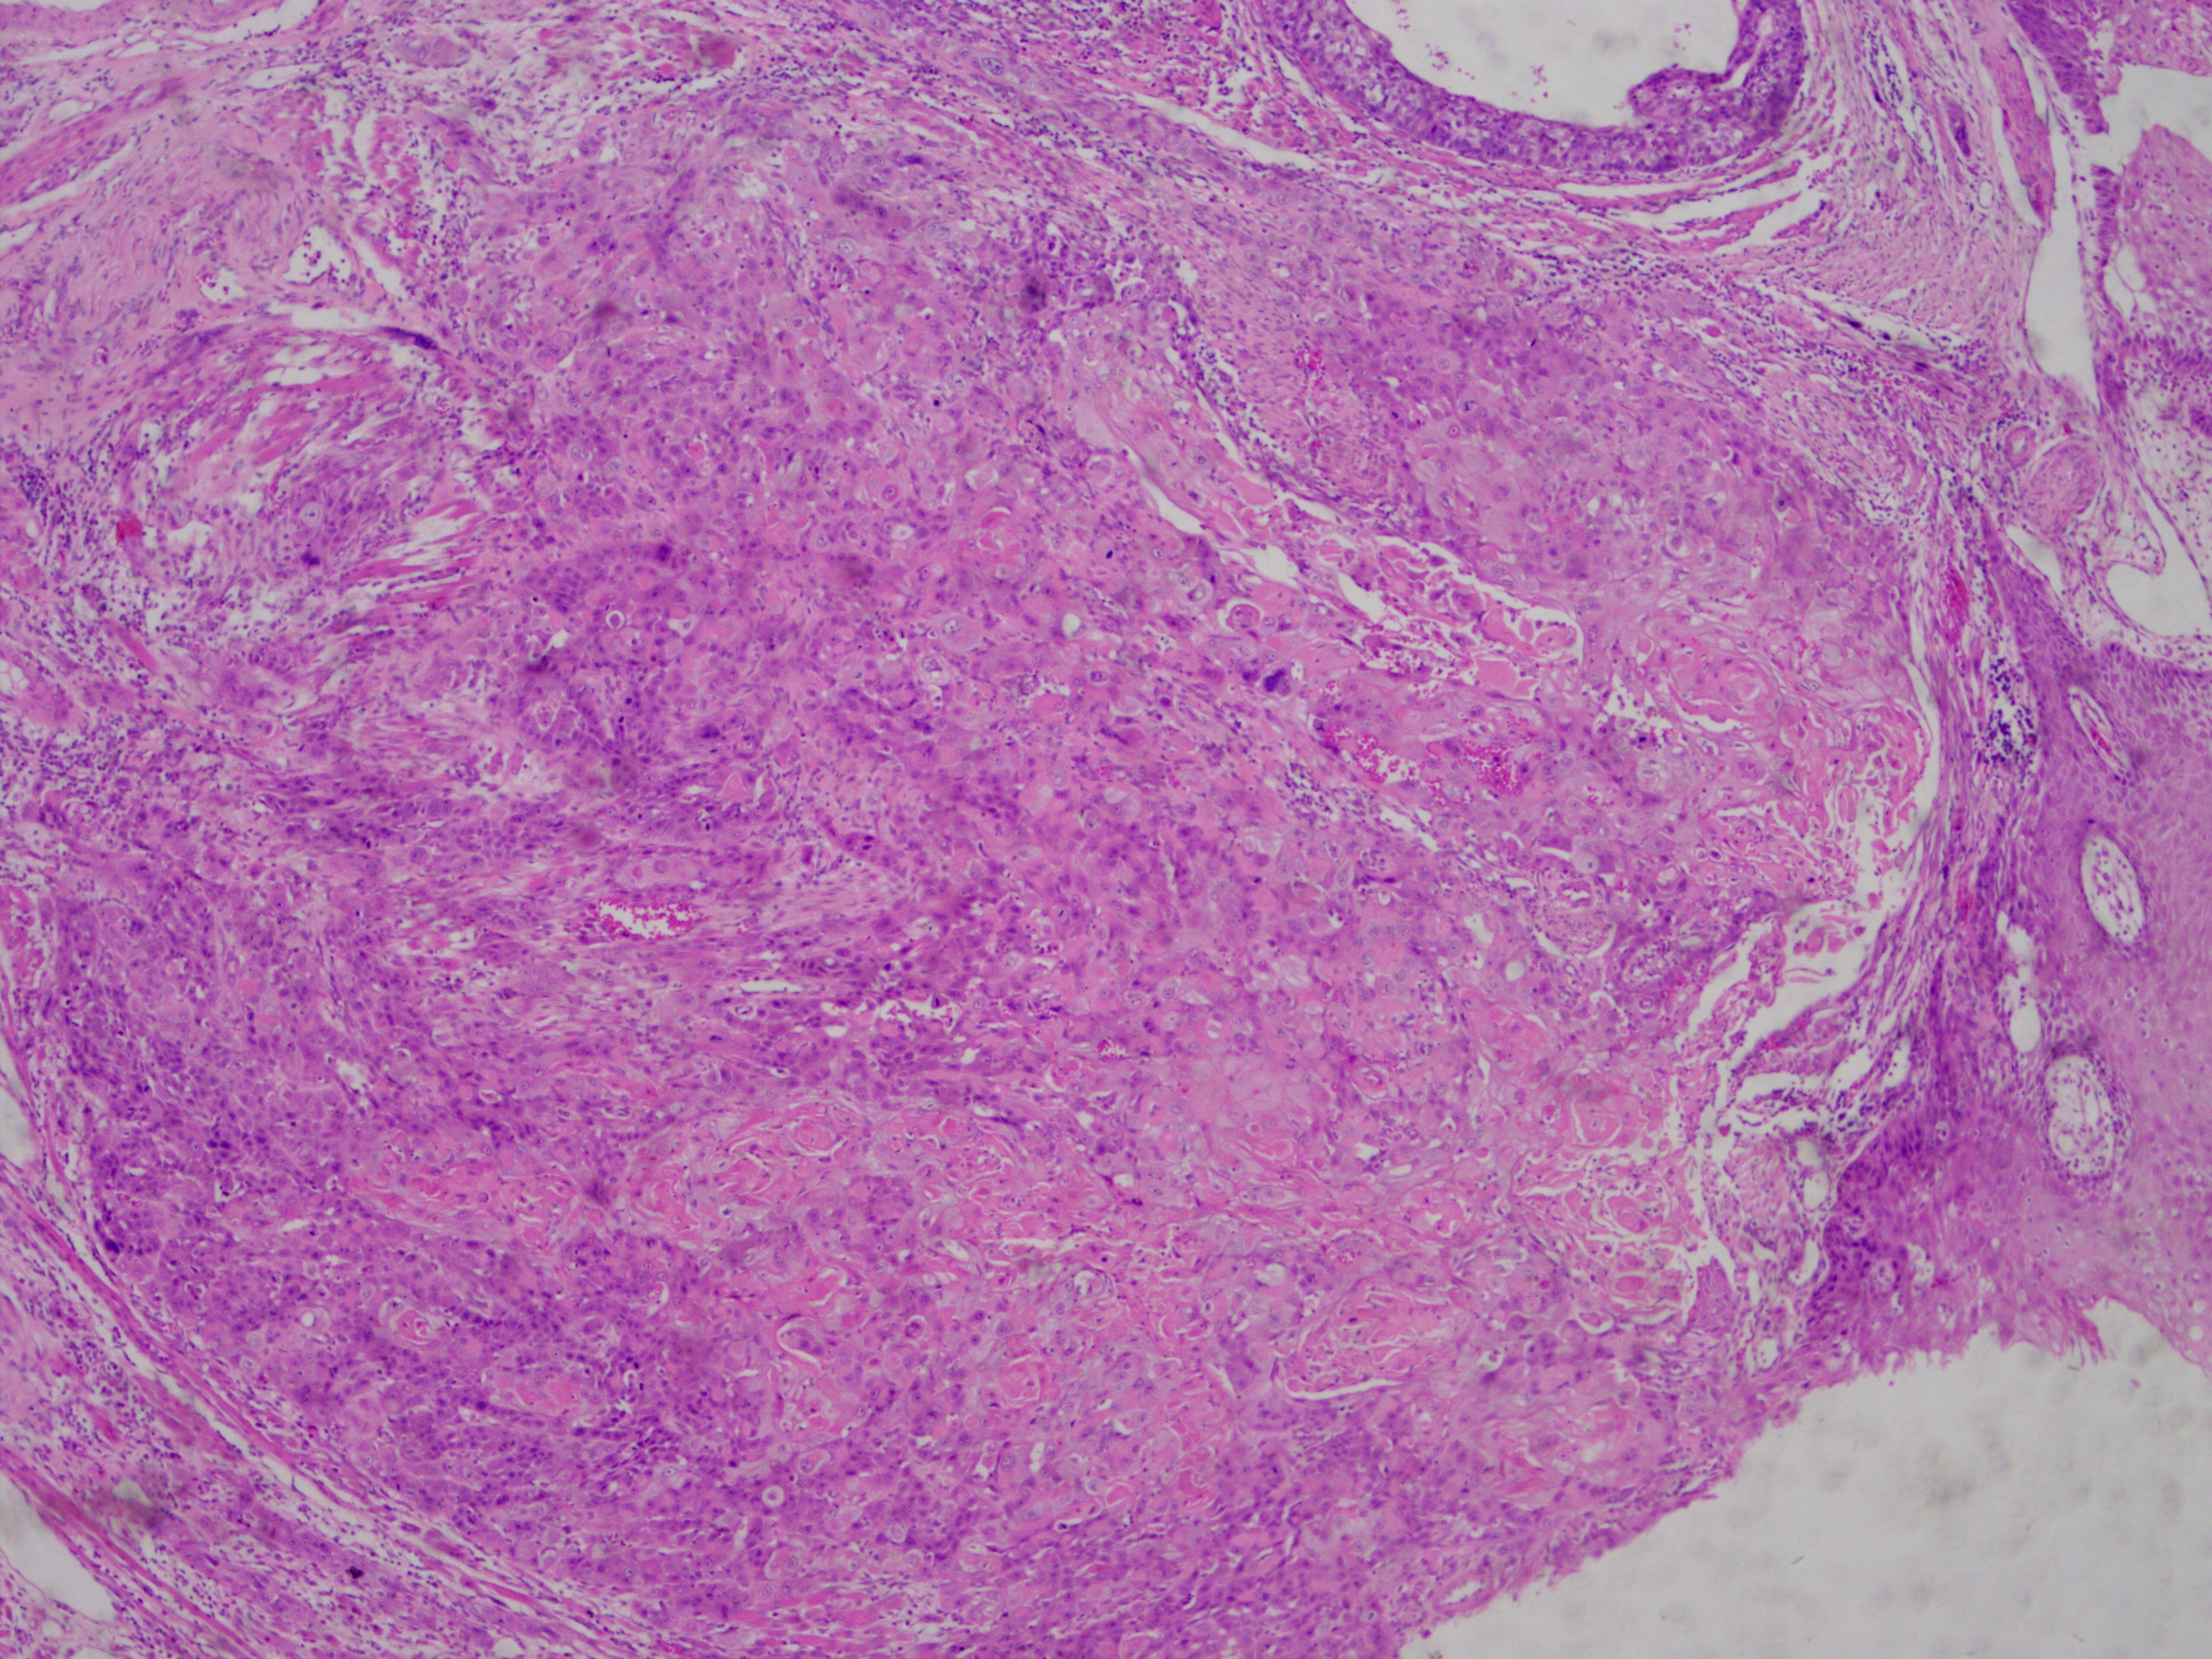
(H&E, 4x objective)
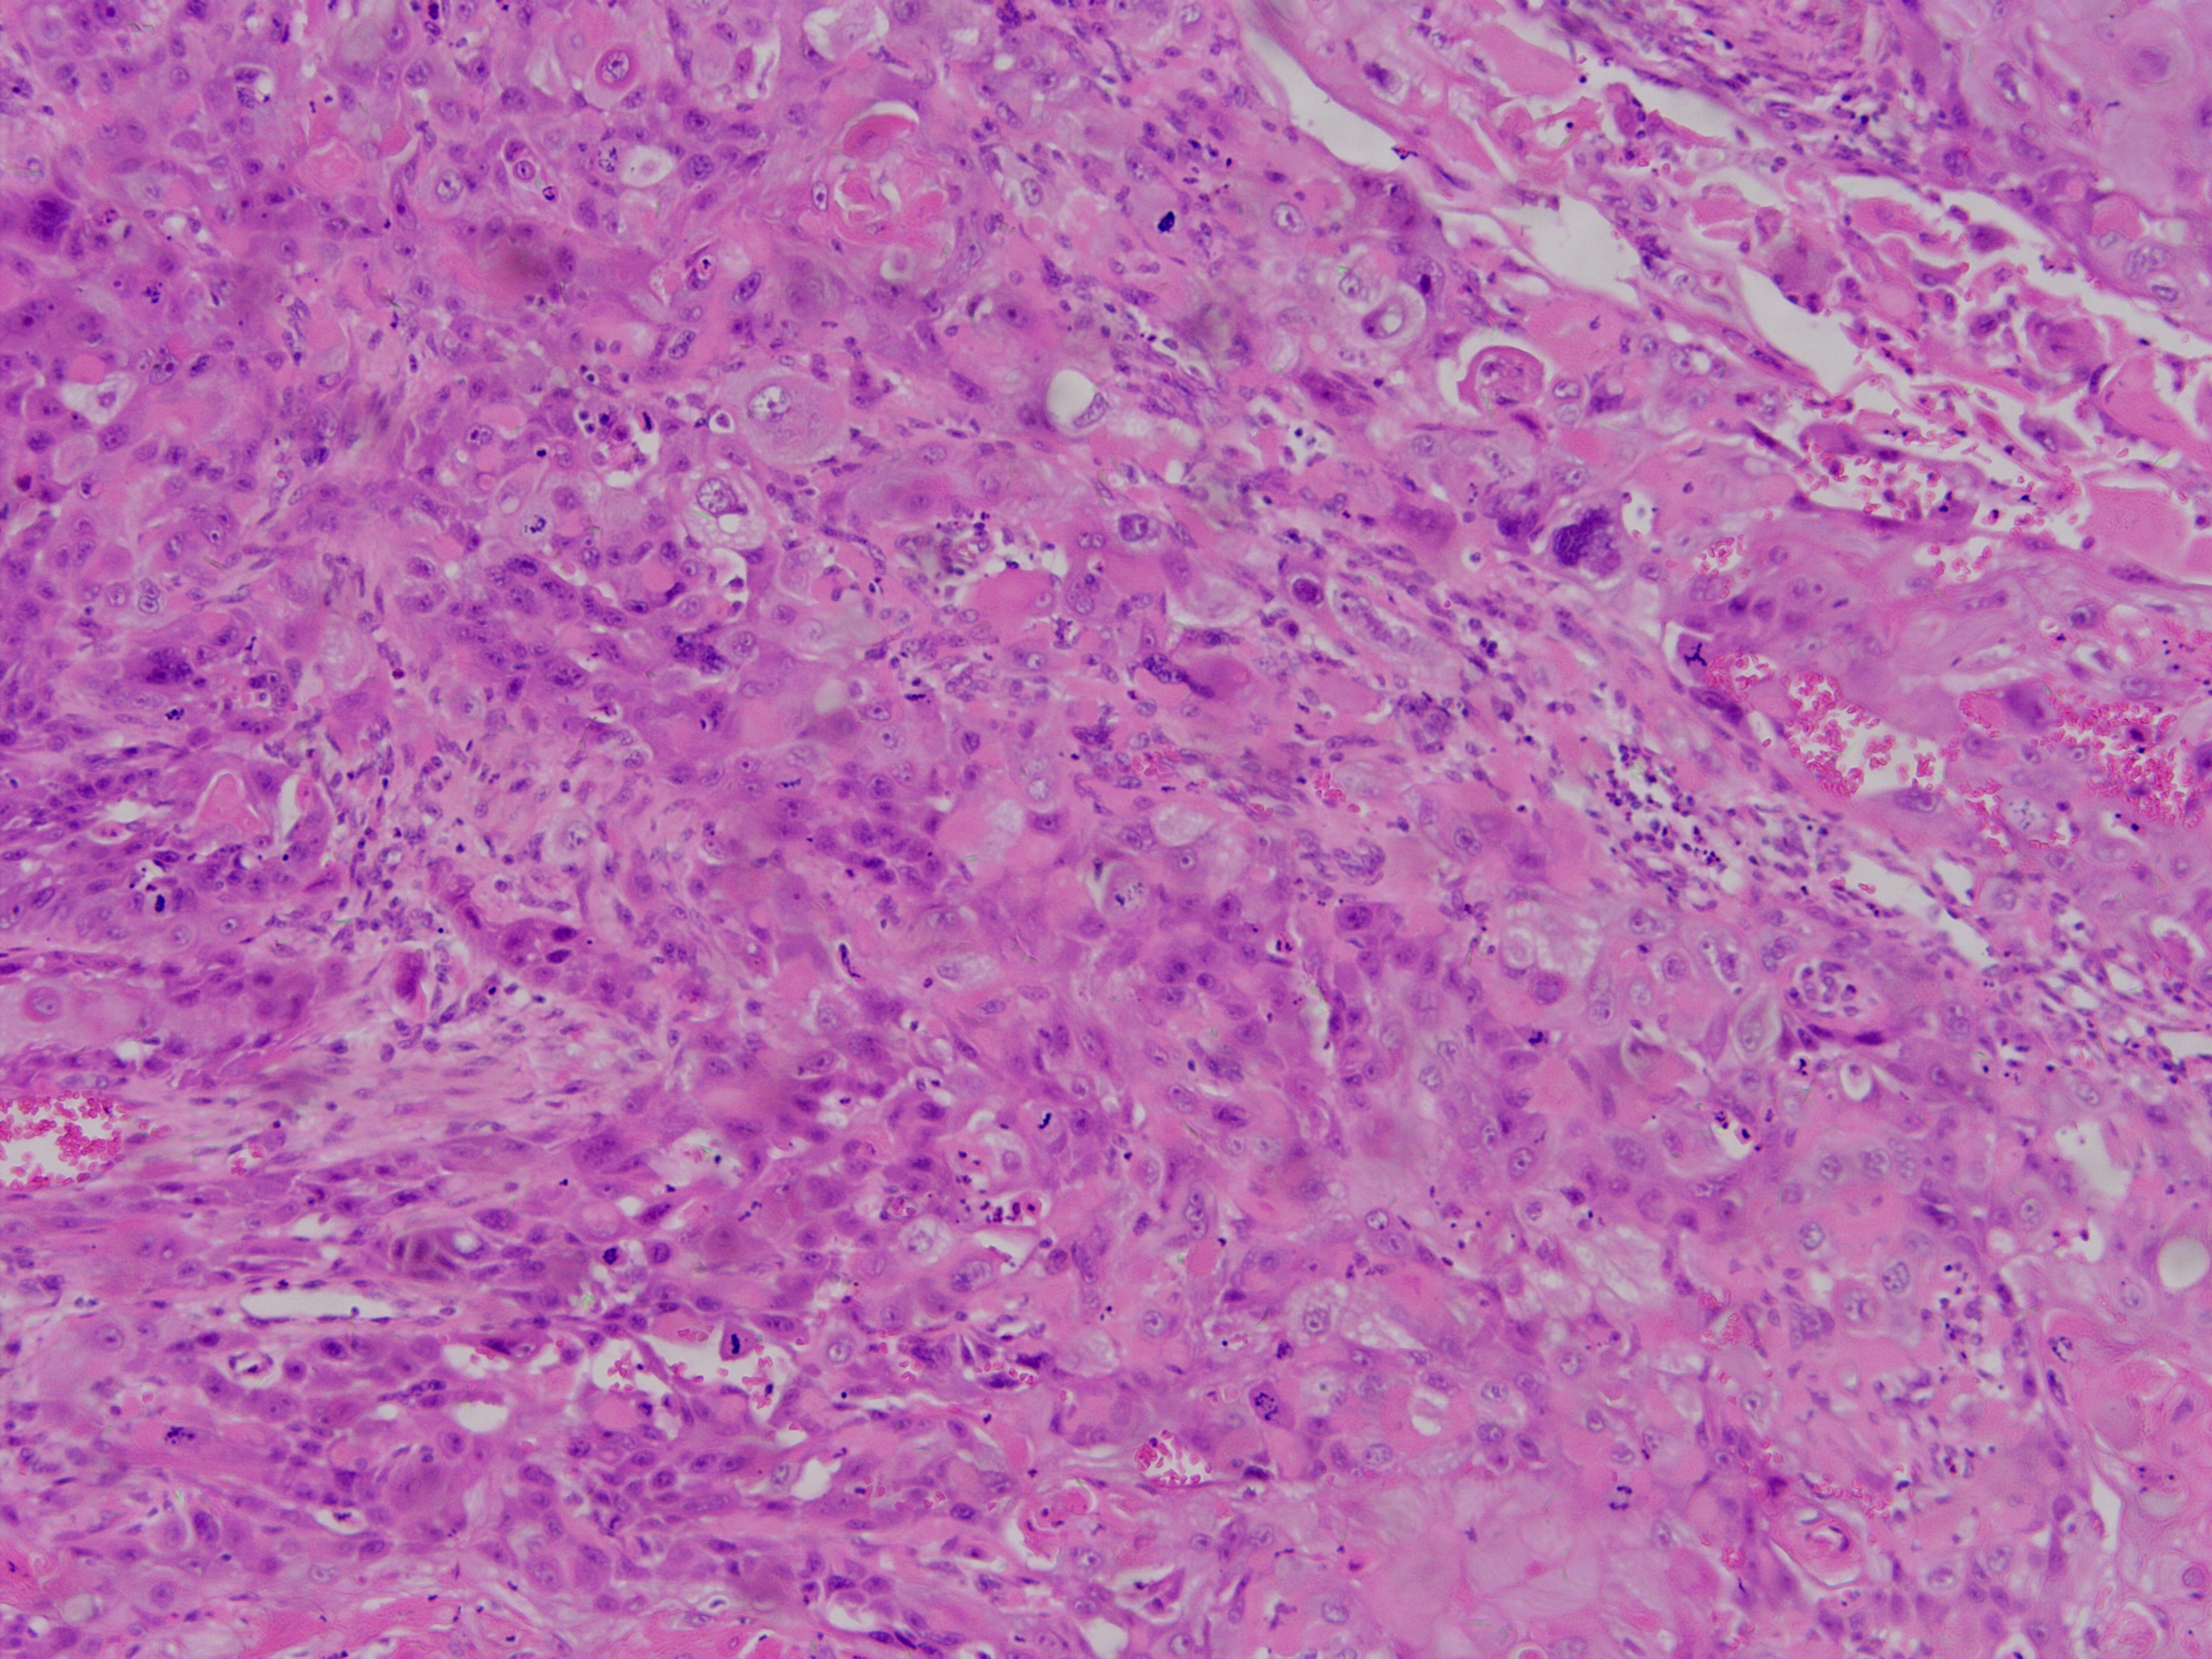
(H&E, 10x objective)
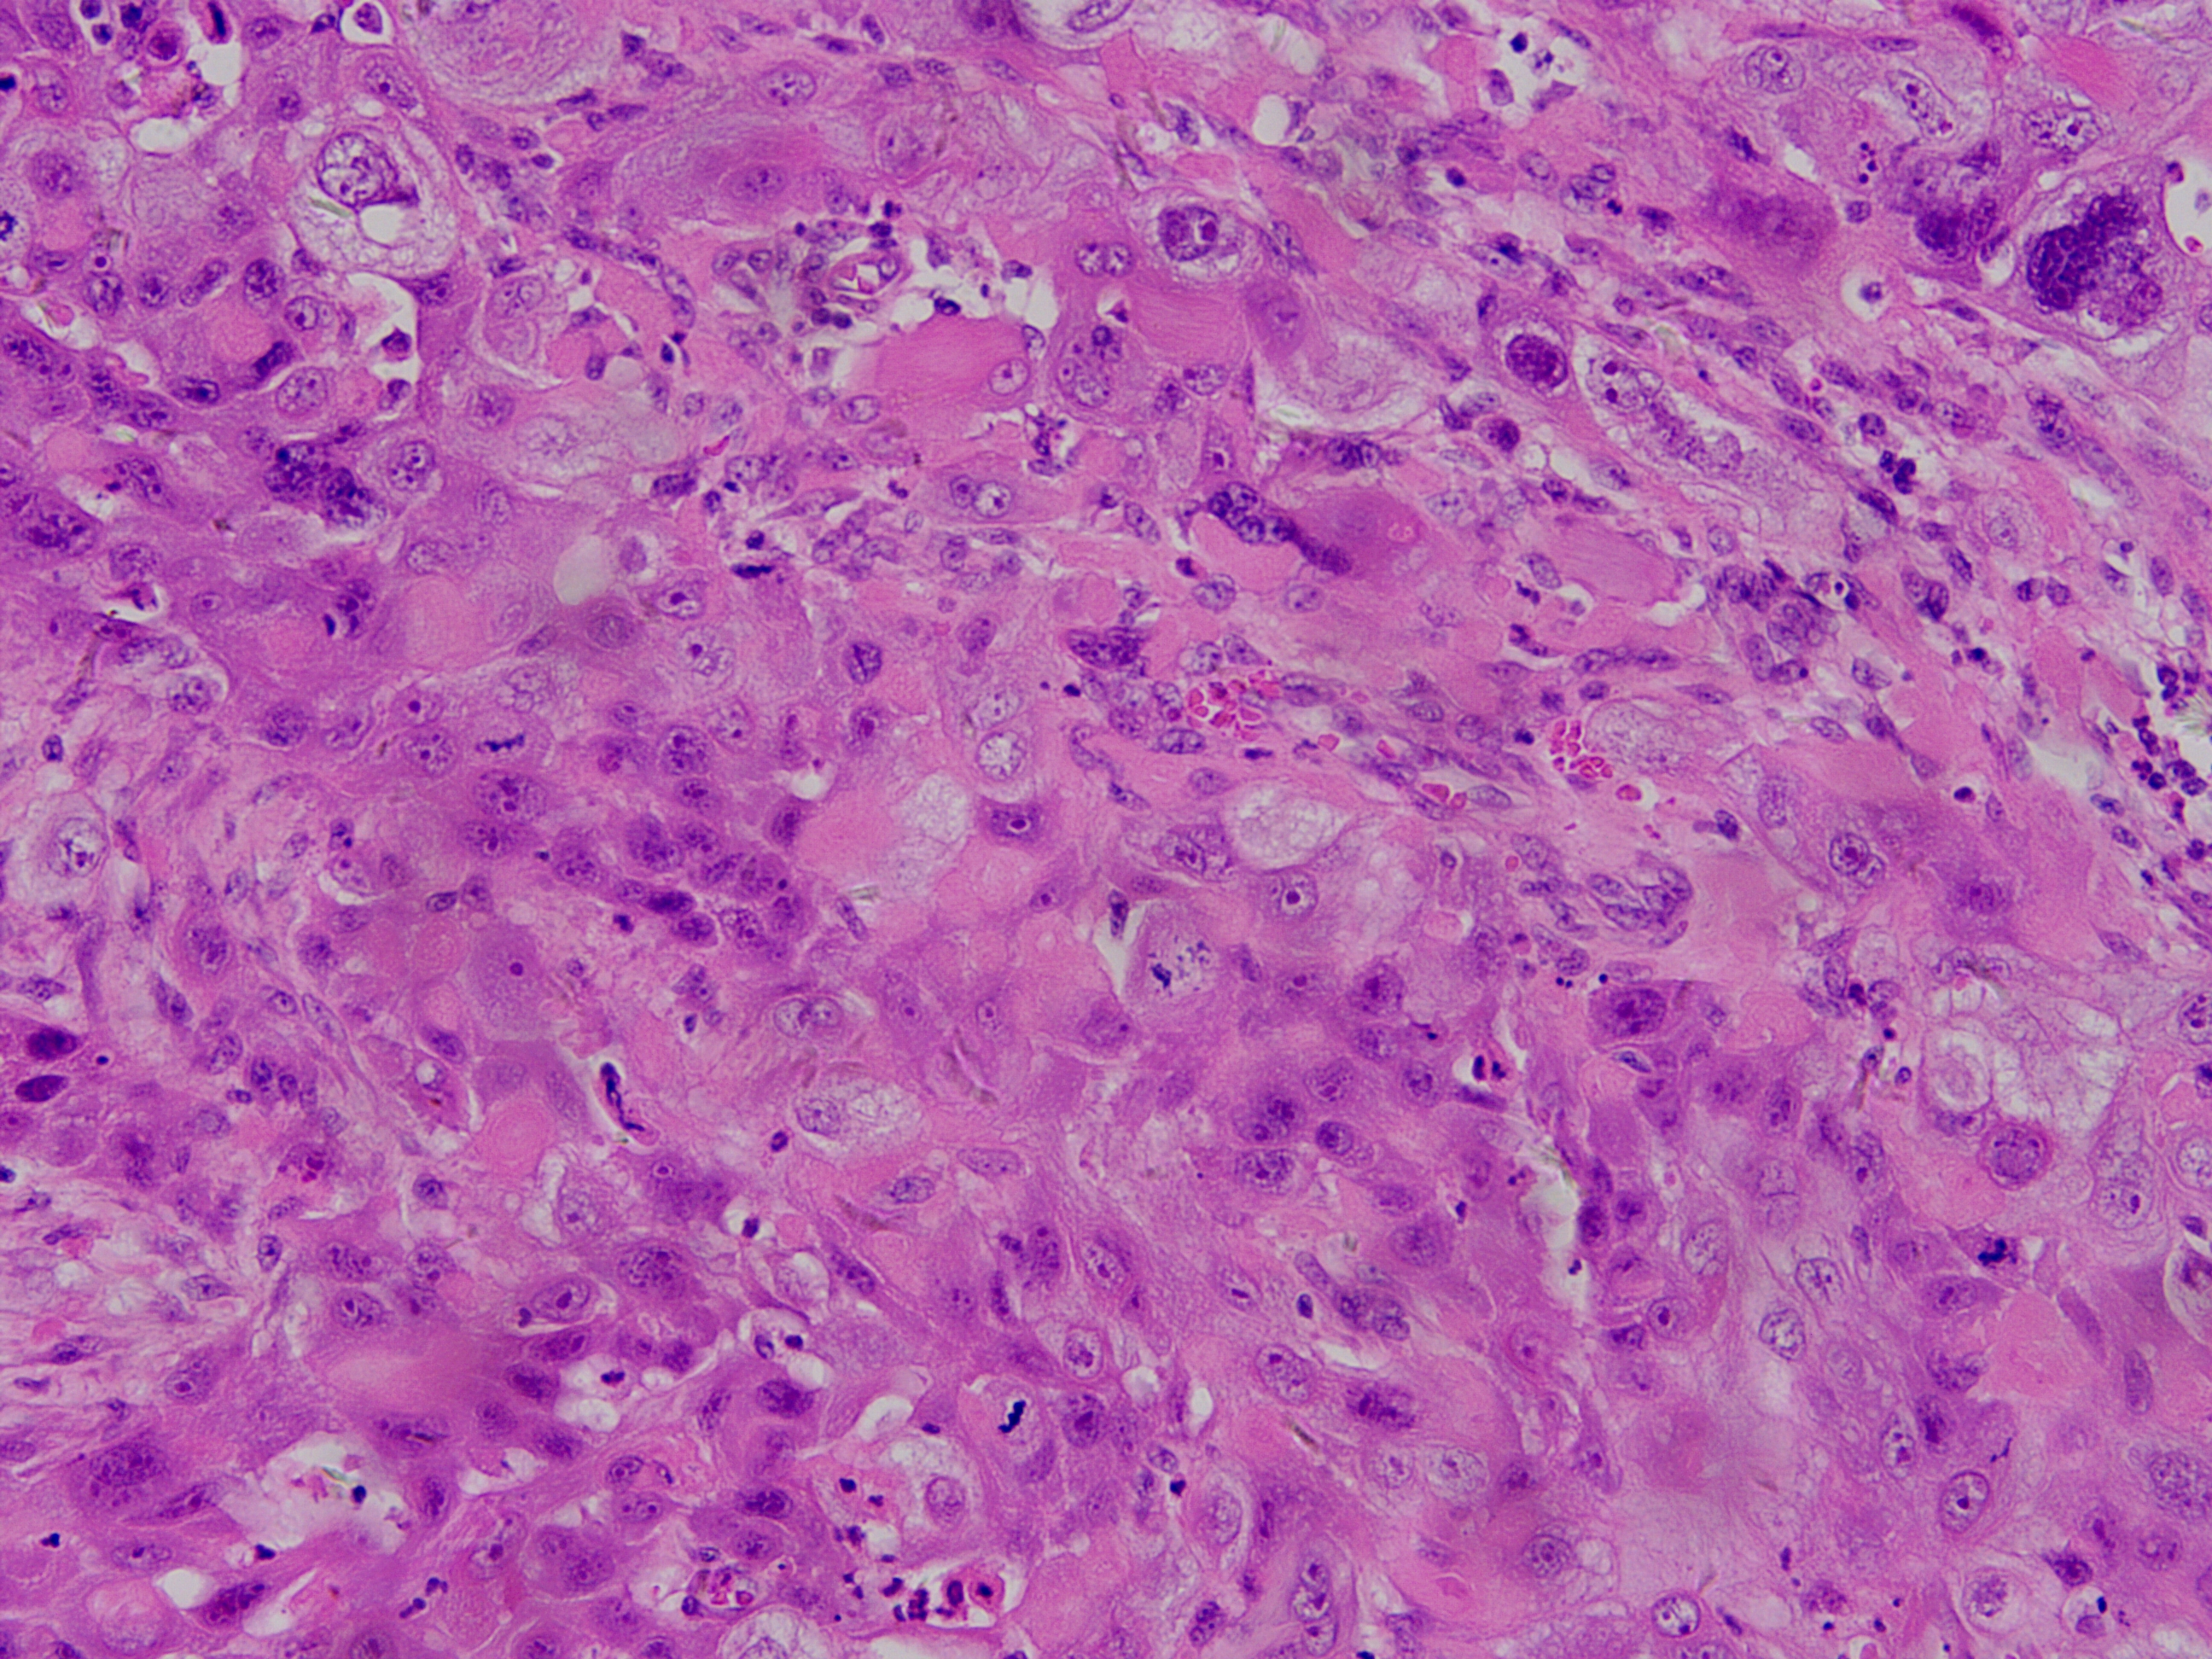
(H&E, 20x objective)
H&E section from the tongue showing the lesion.
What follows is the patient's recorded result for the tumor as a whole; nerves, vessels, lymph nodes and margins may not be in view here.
The diagnosis is squamous cell carcinoma (SCC). The record does not list vascular invasion, perineural invasion or metastasis to head and neck lymph nodes. The surgical margin was recorded as negative.